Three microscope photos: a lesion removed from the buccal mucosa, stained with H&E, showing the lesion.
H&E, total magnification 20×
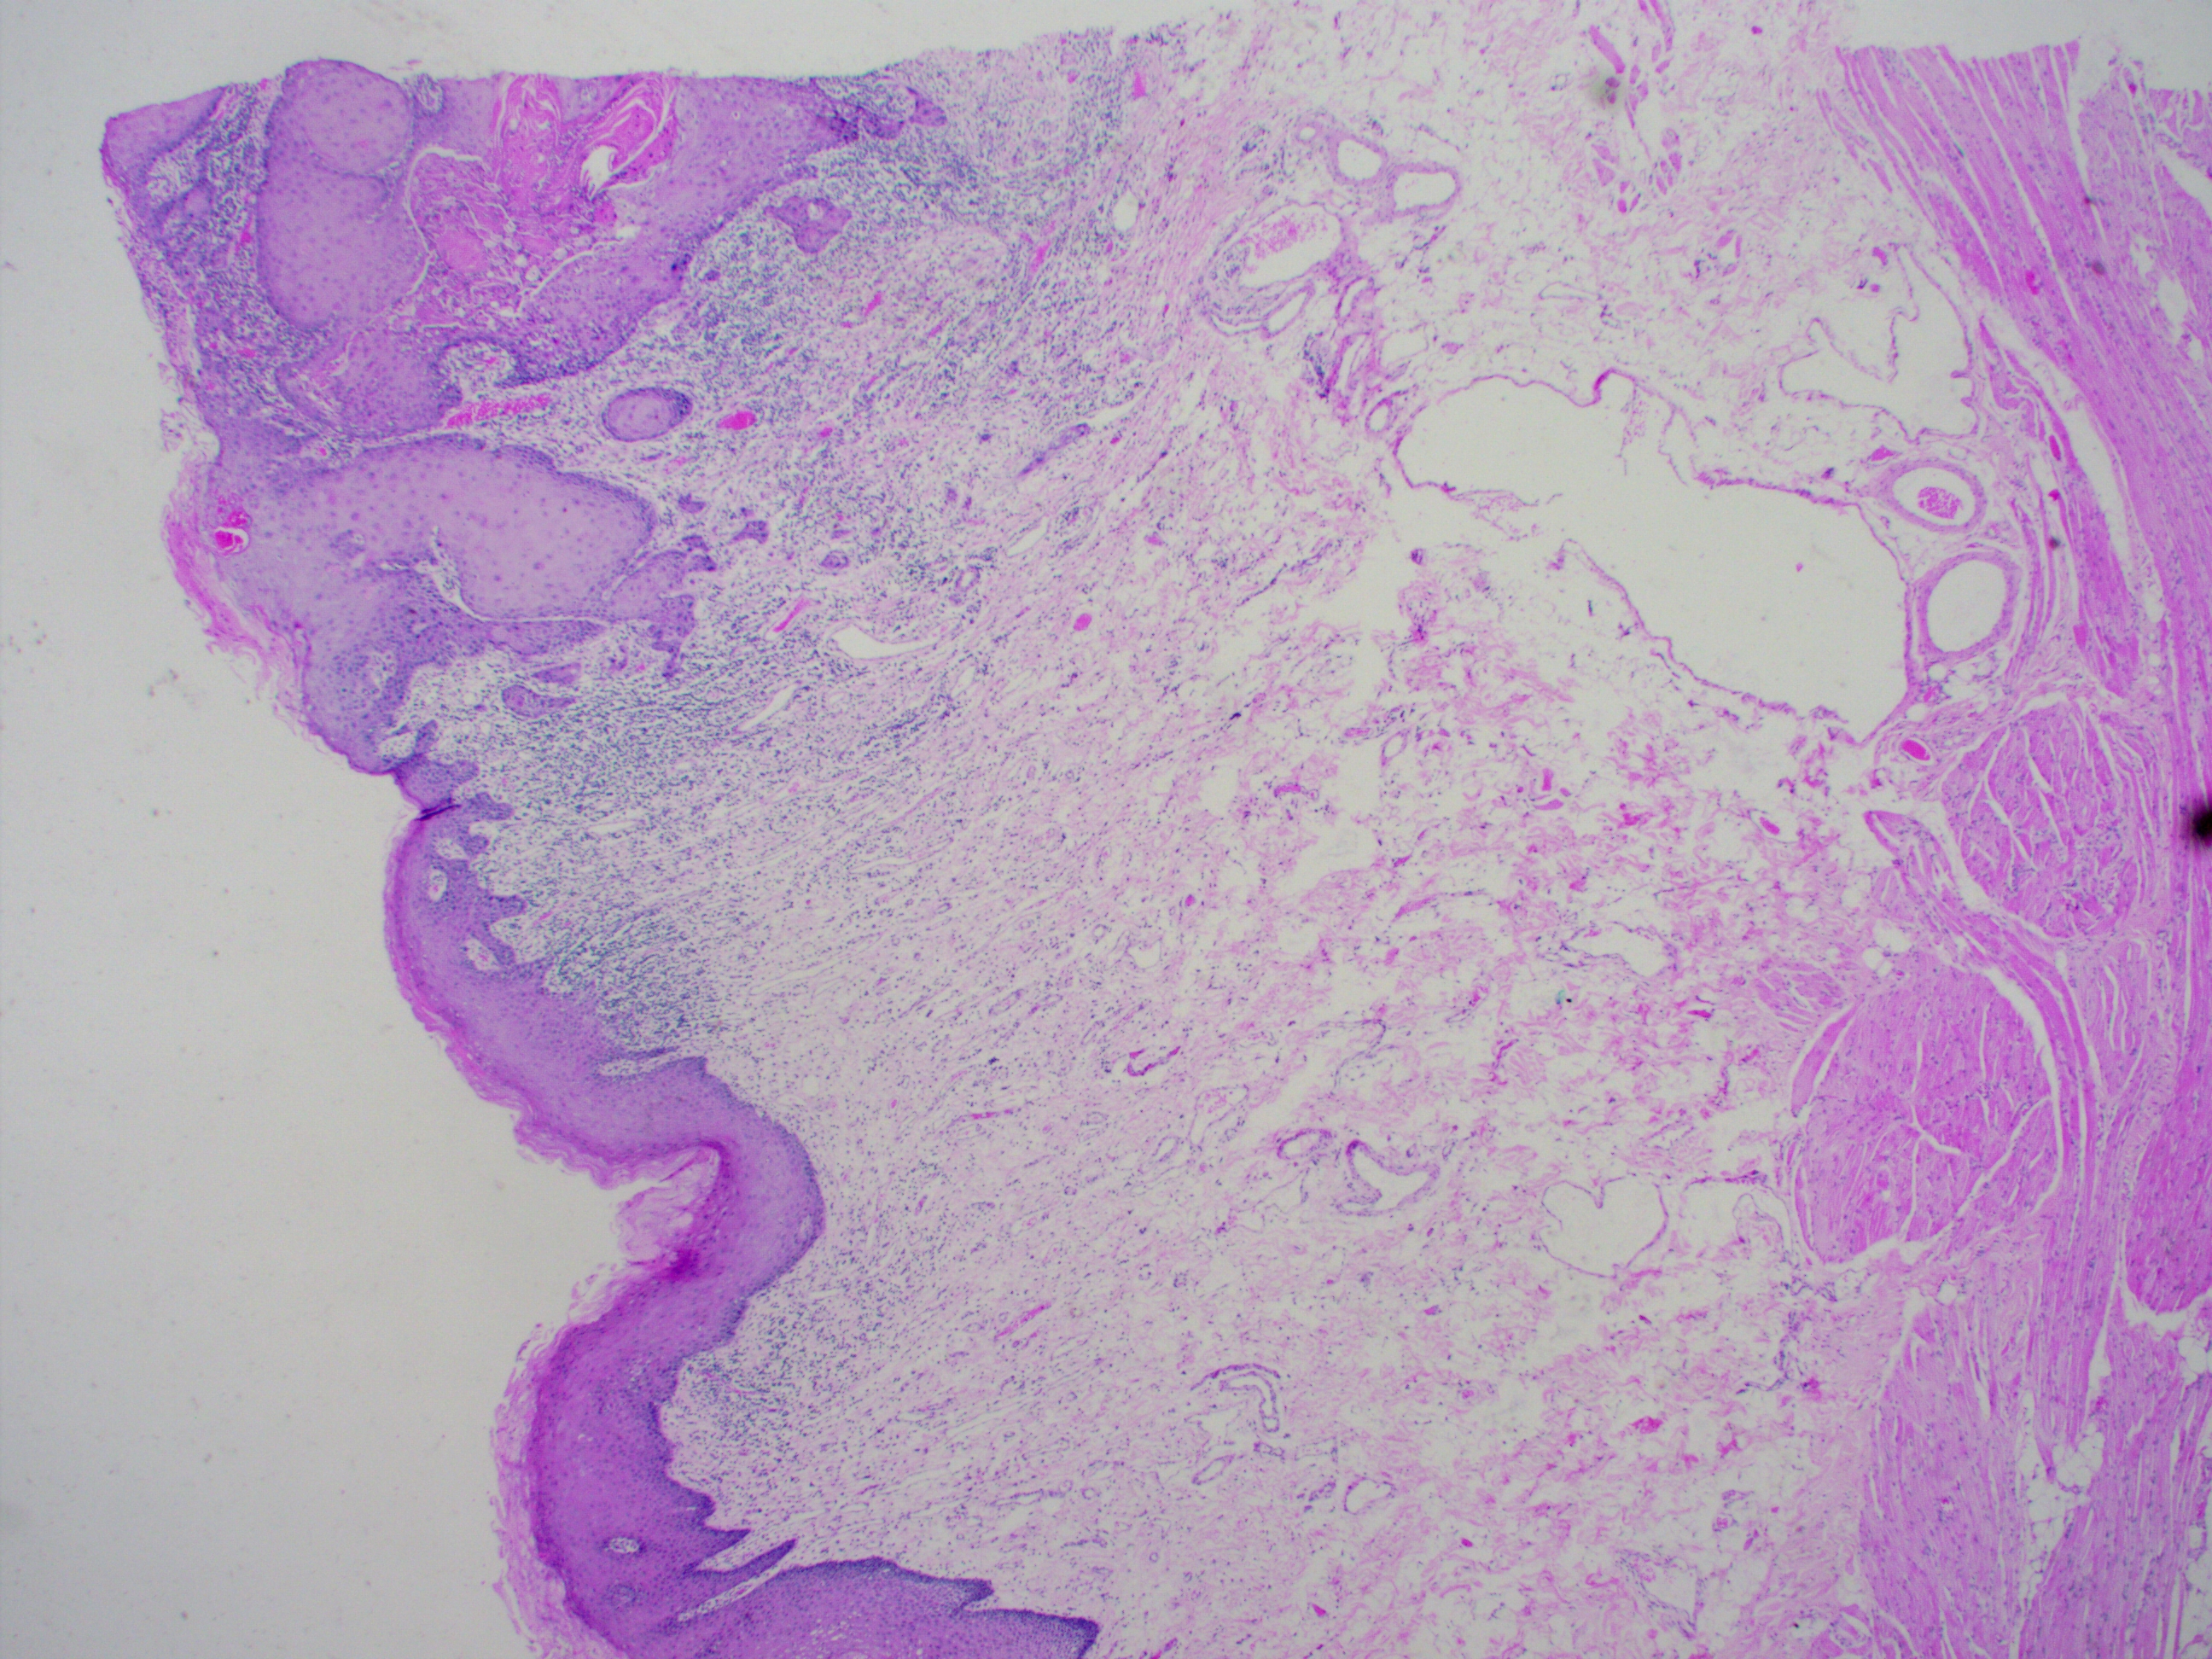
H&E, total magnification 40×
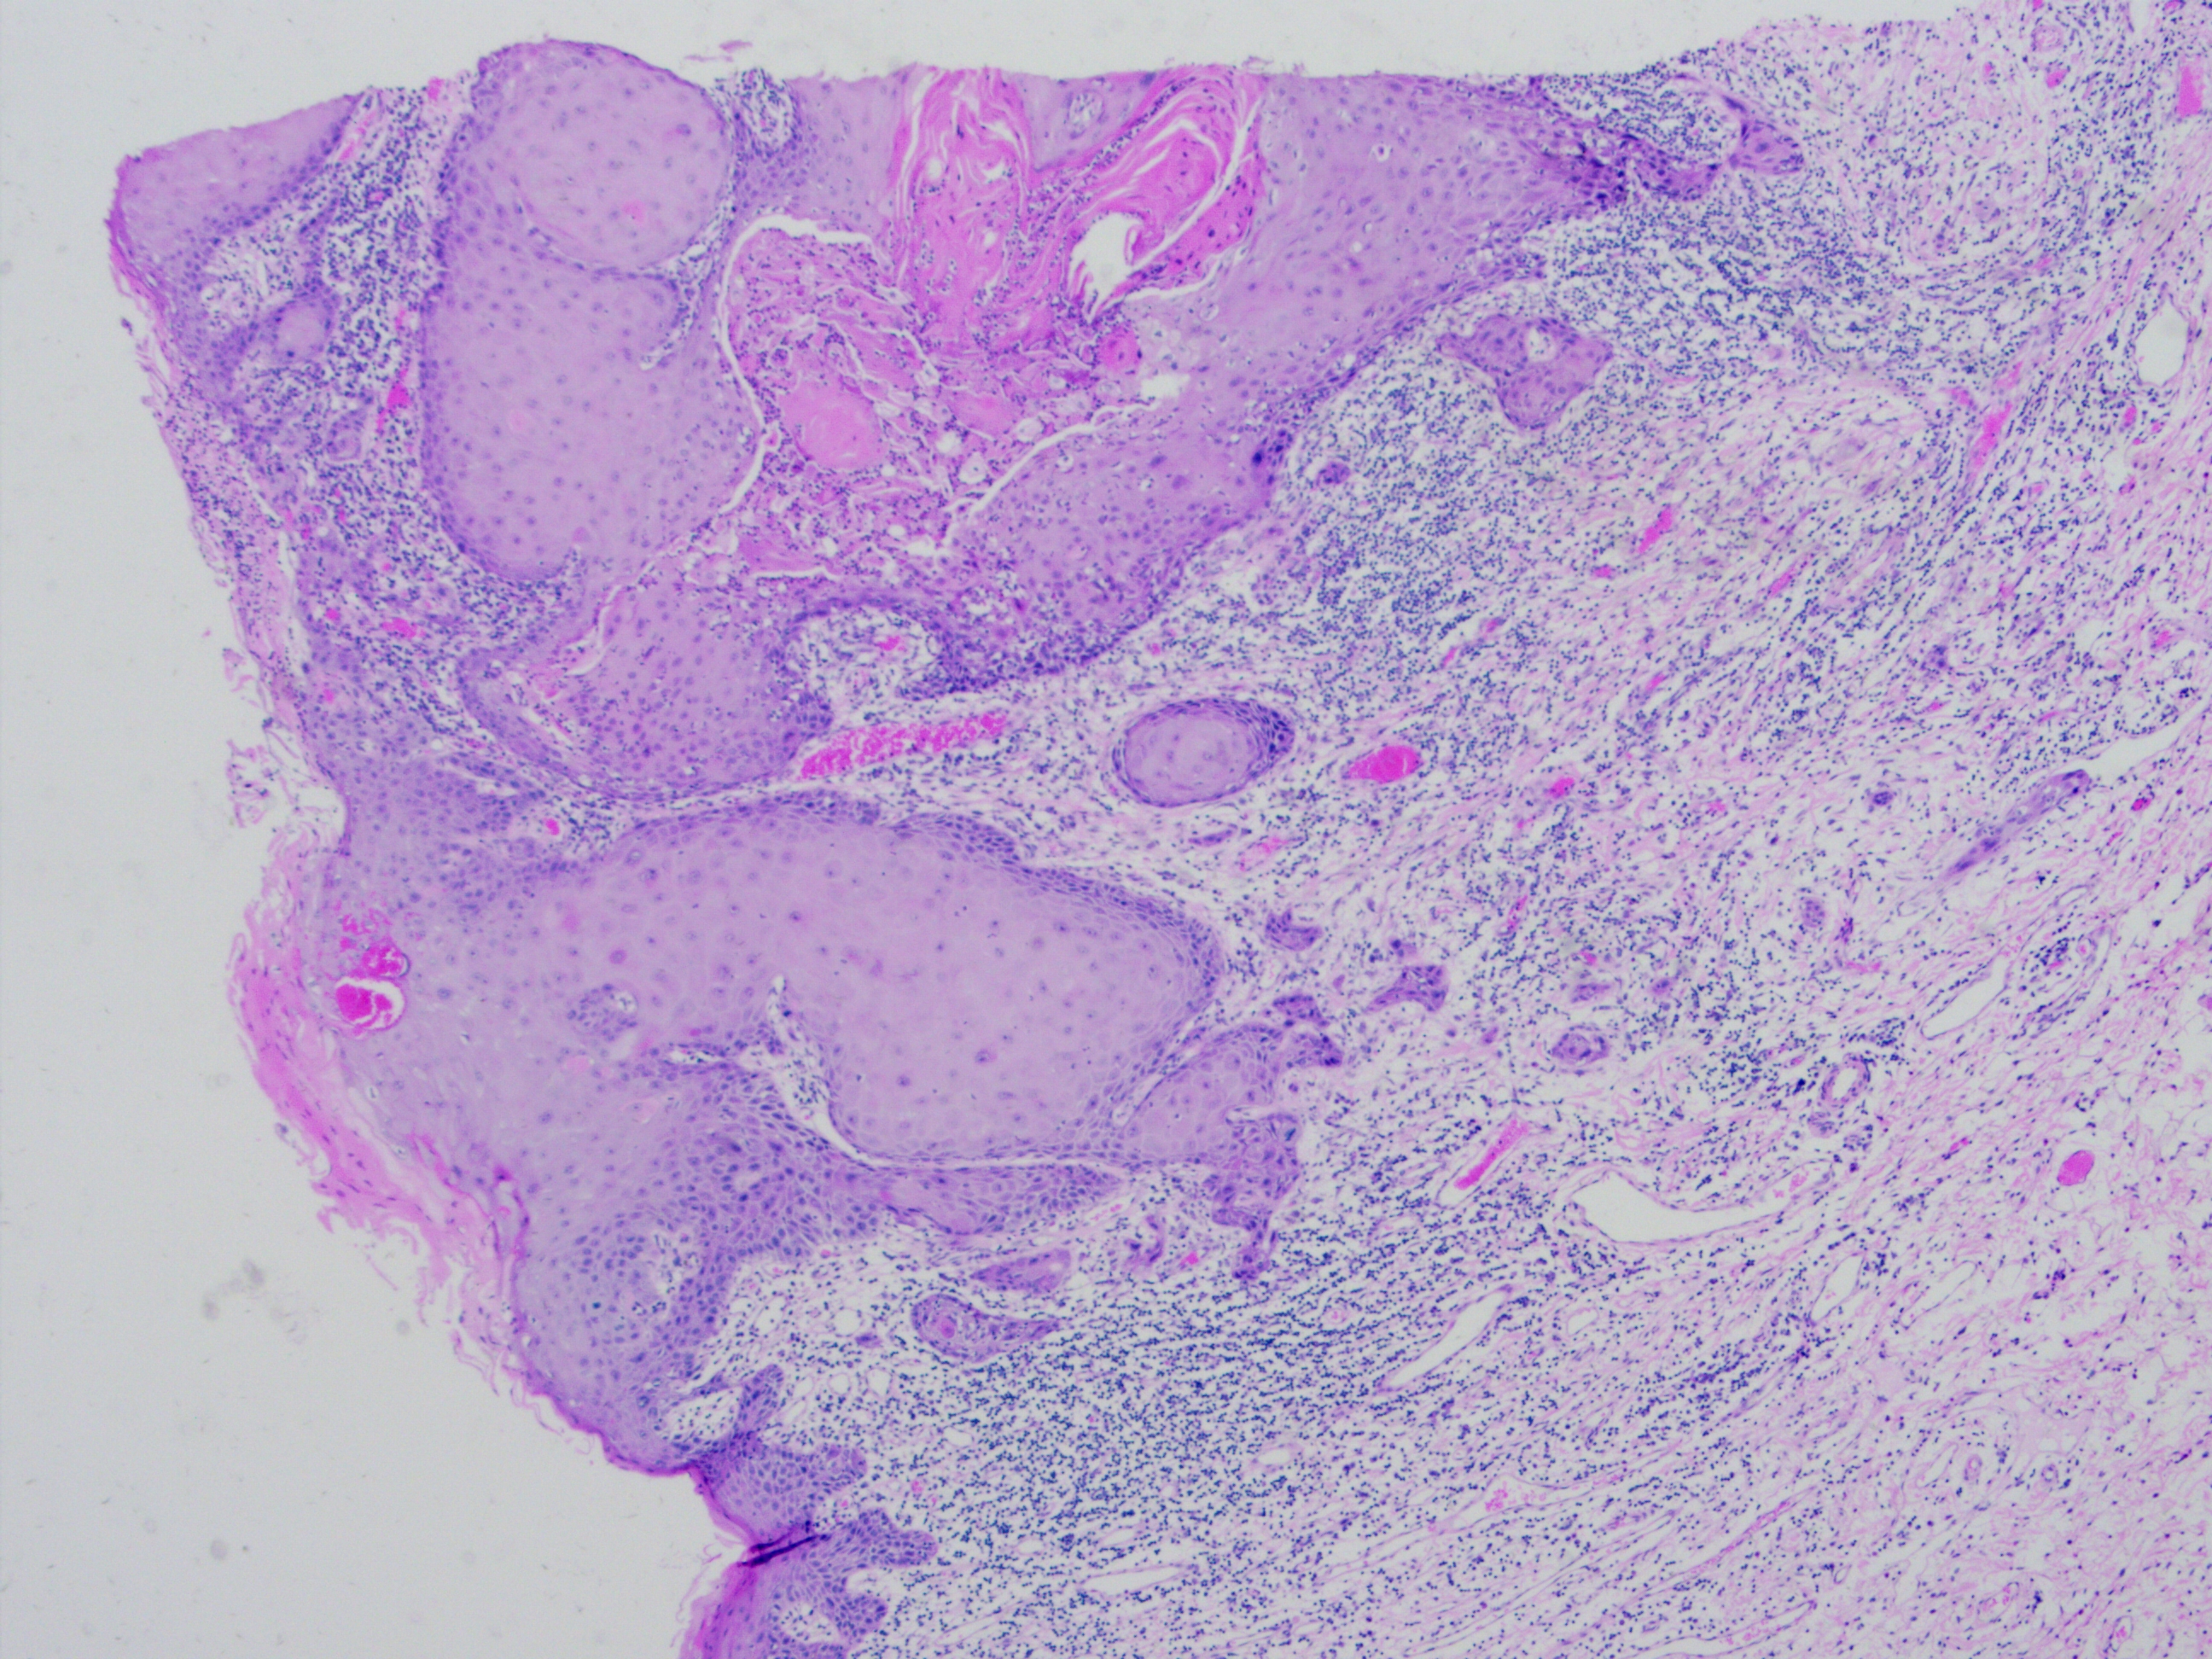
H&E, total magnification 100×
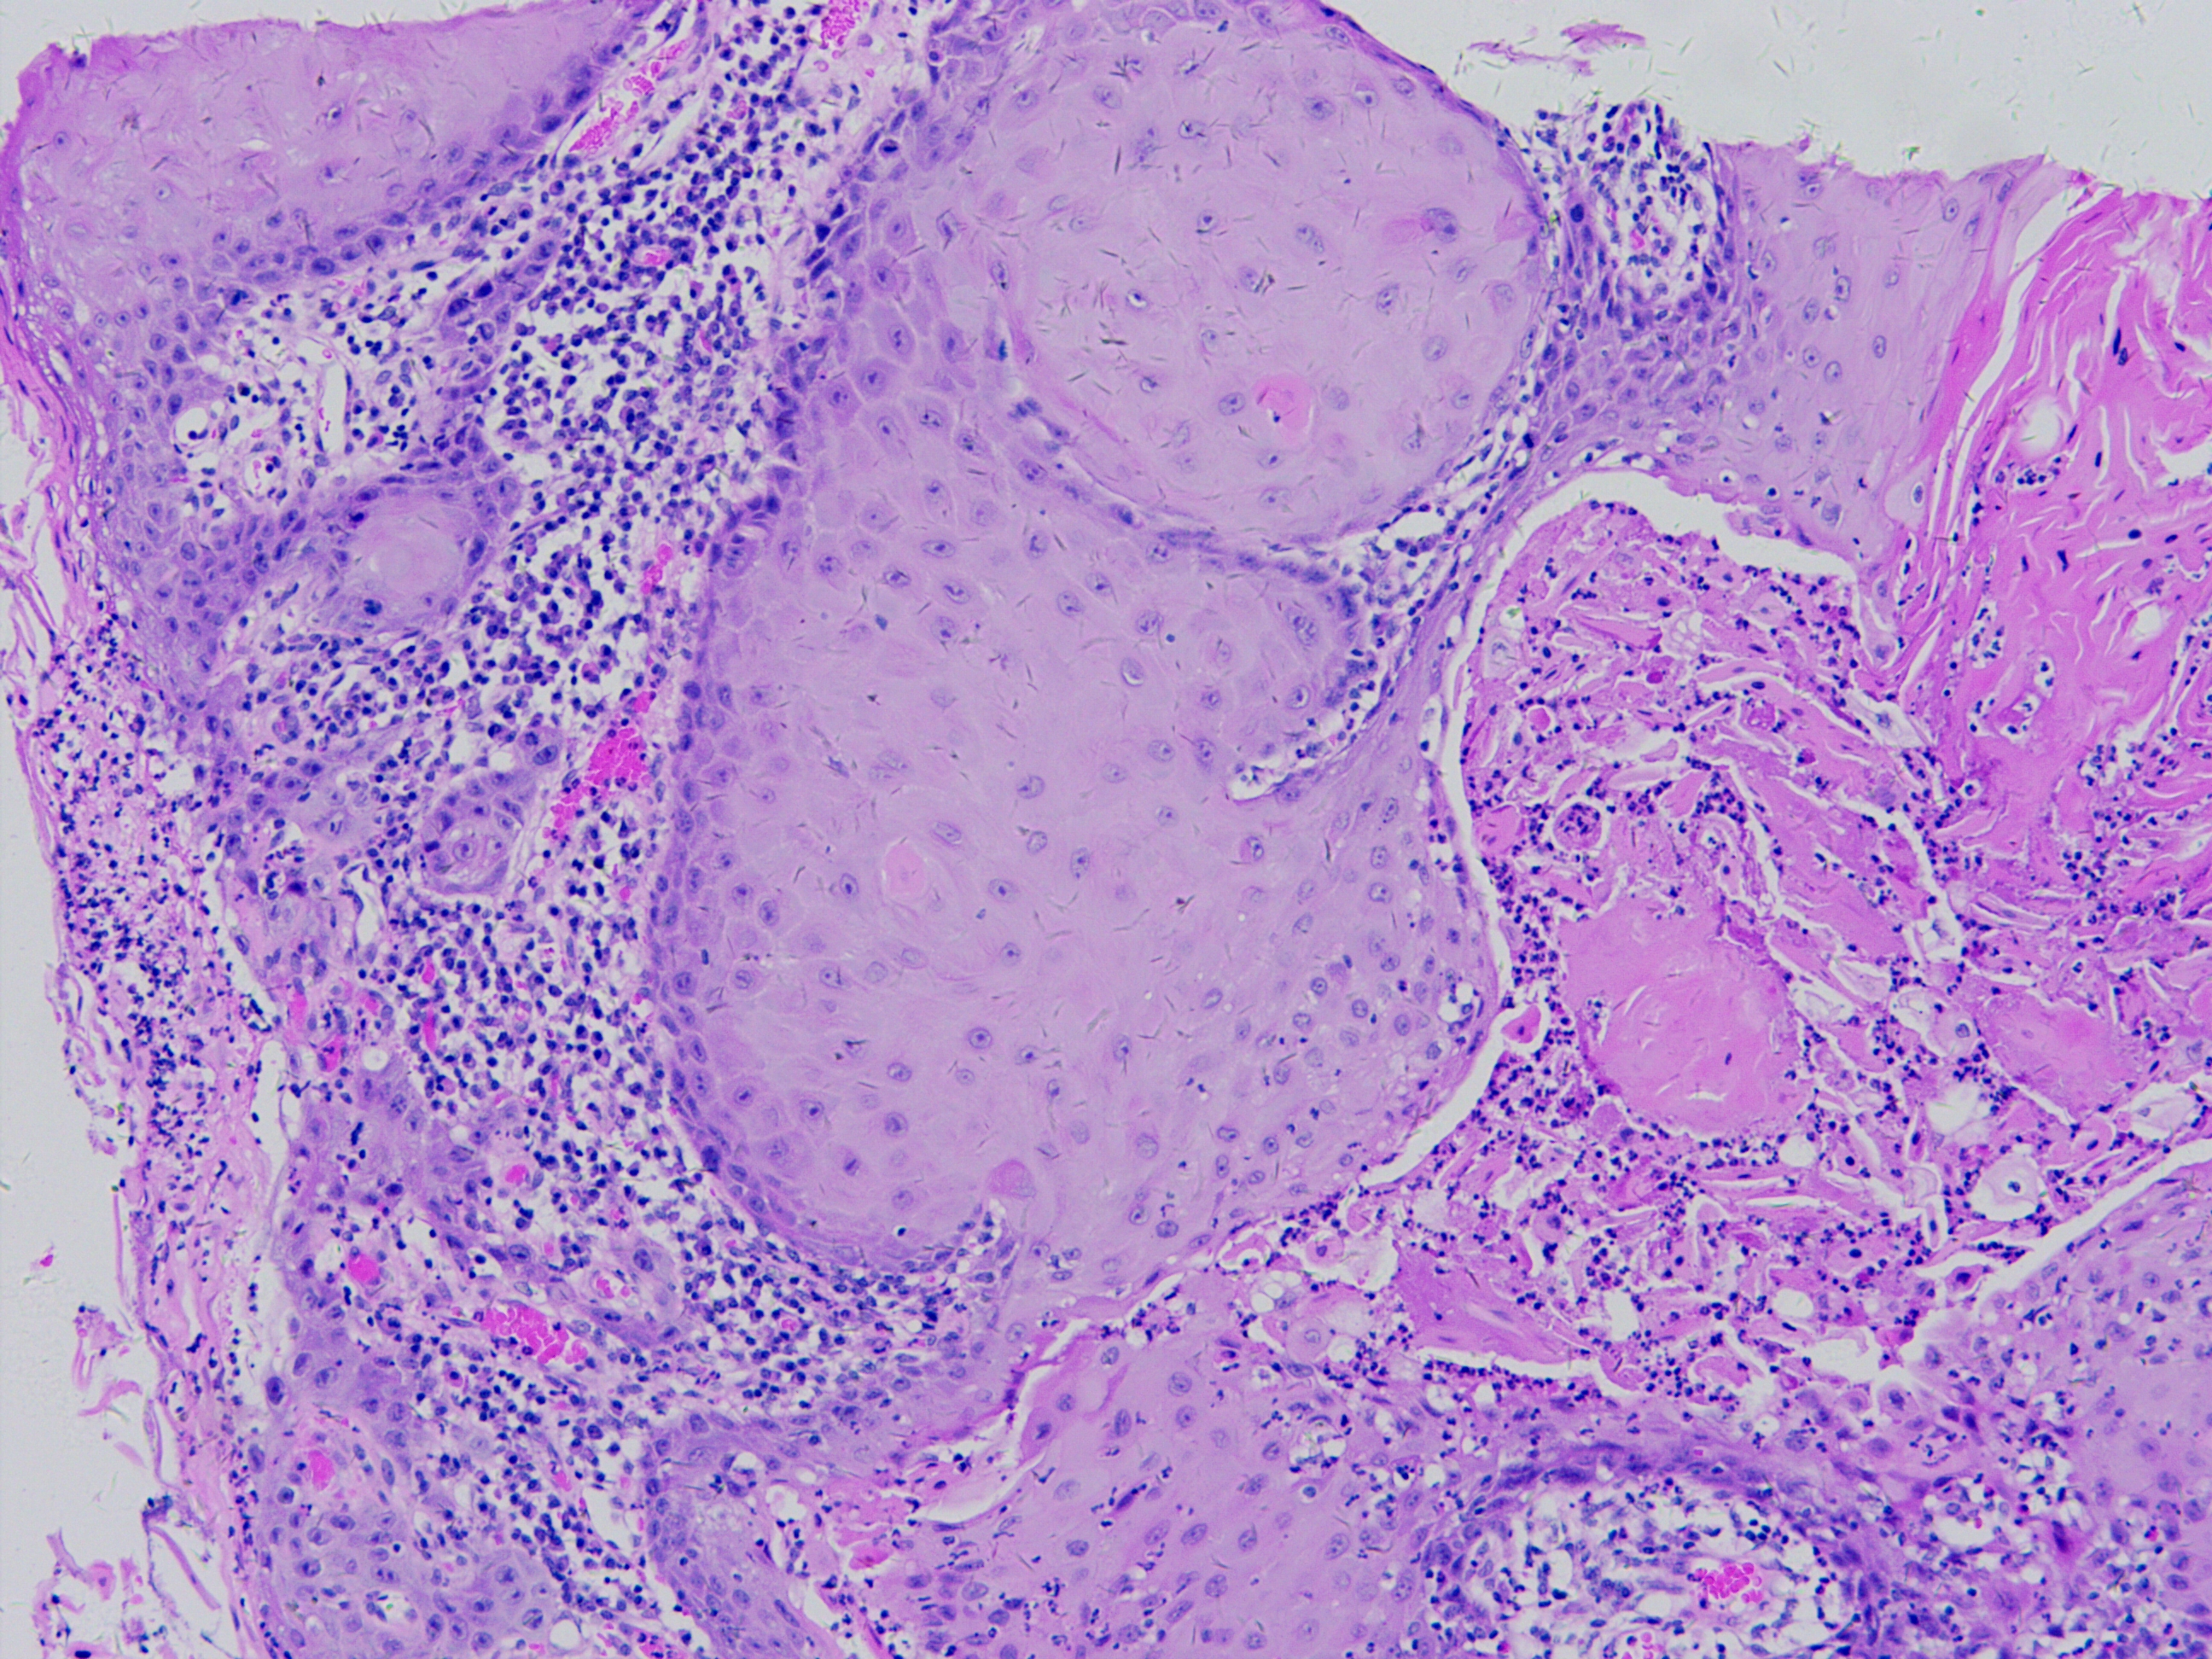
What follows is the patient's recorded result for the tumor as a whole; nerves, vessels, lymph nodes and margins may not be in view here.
The diagnosis is moderately differentiated squamous cell carcinoma of the inner cheek. Recorded findings include regional lymph node metastasis. No evidence of vascular invasion or perineural invasion is recorded. The surgical margin was recorded as clear of tumor.